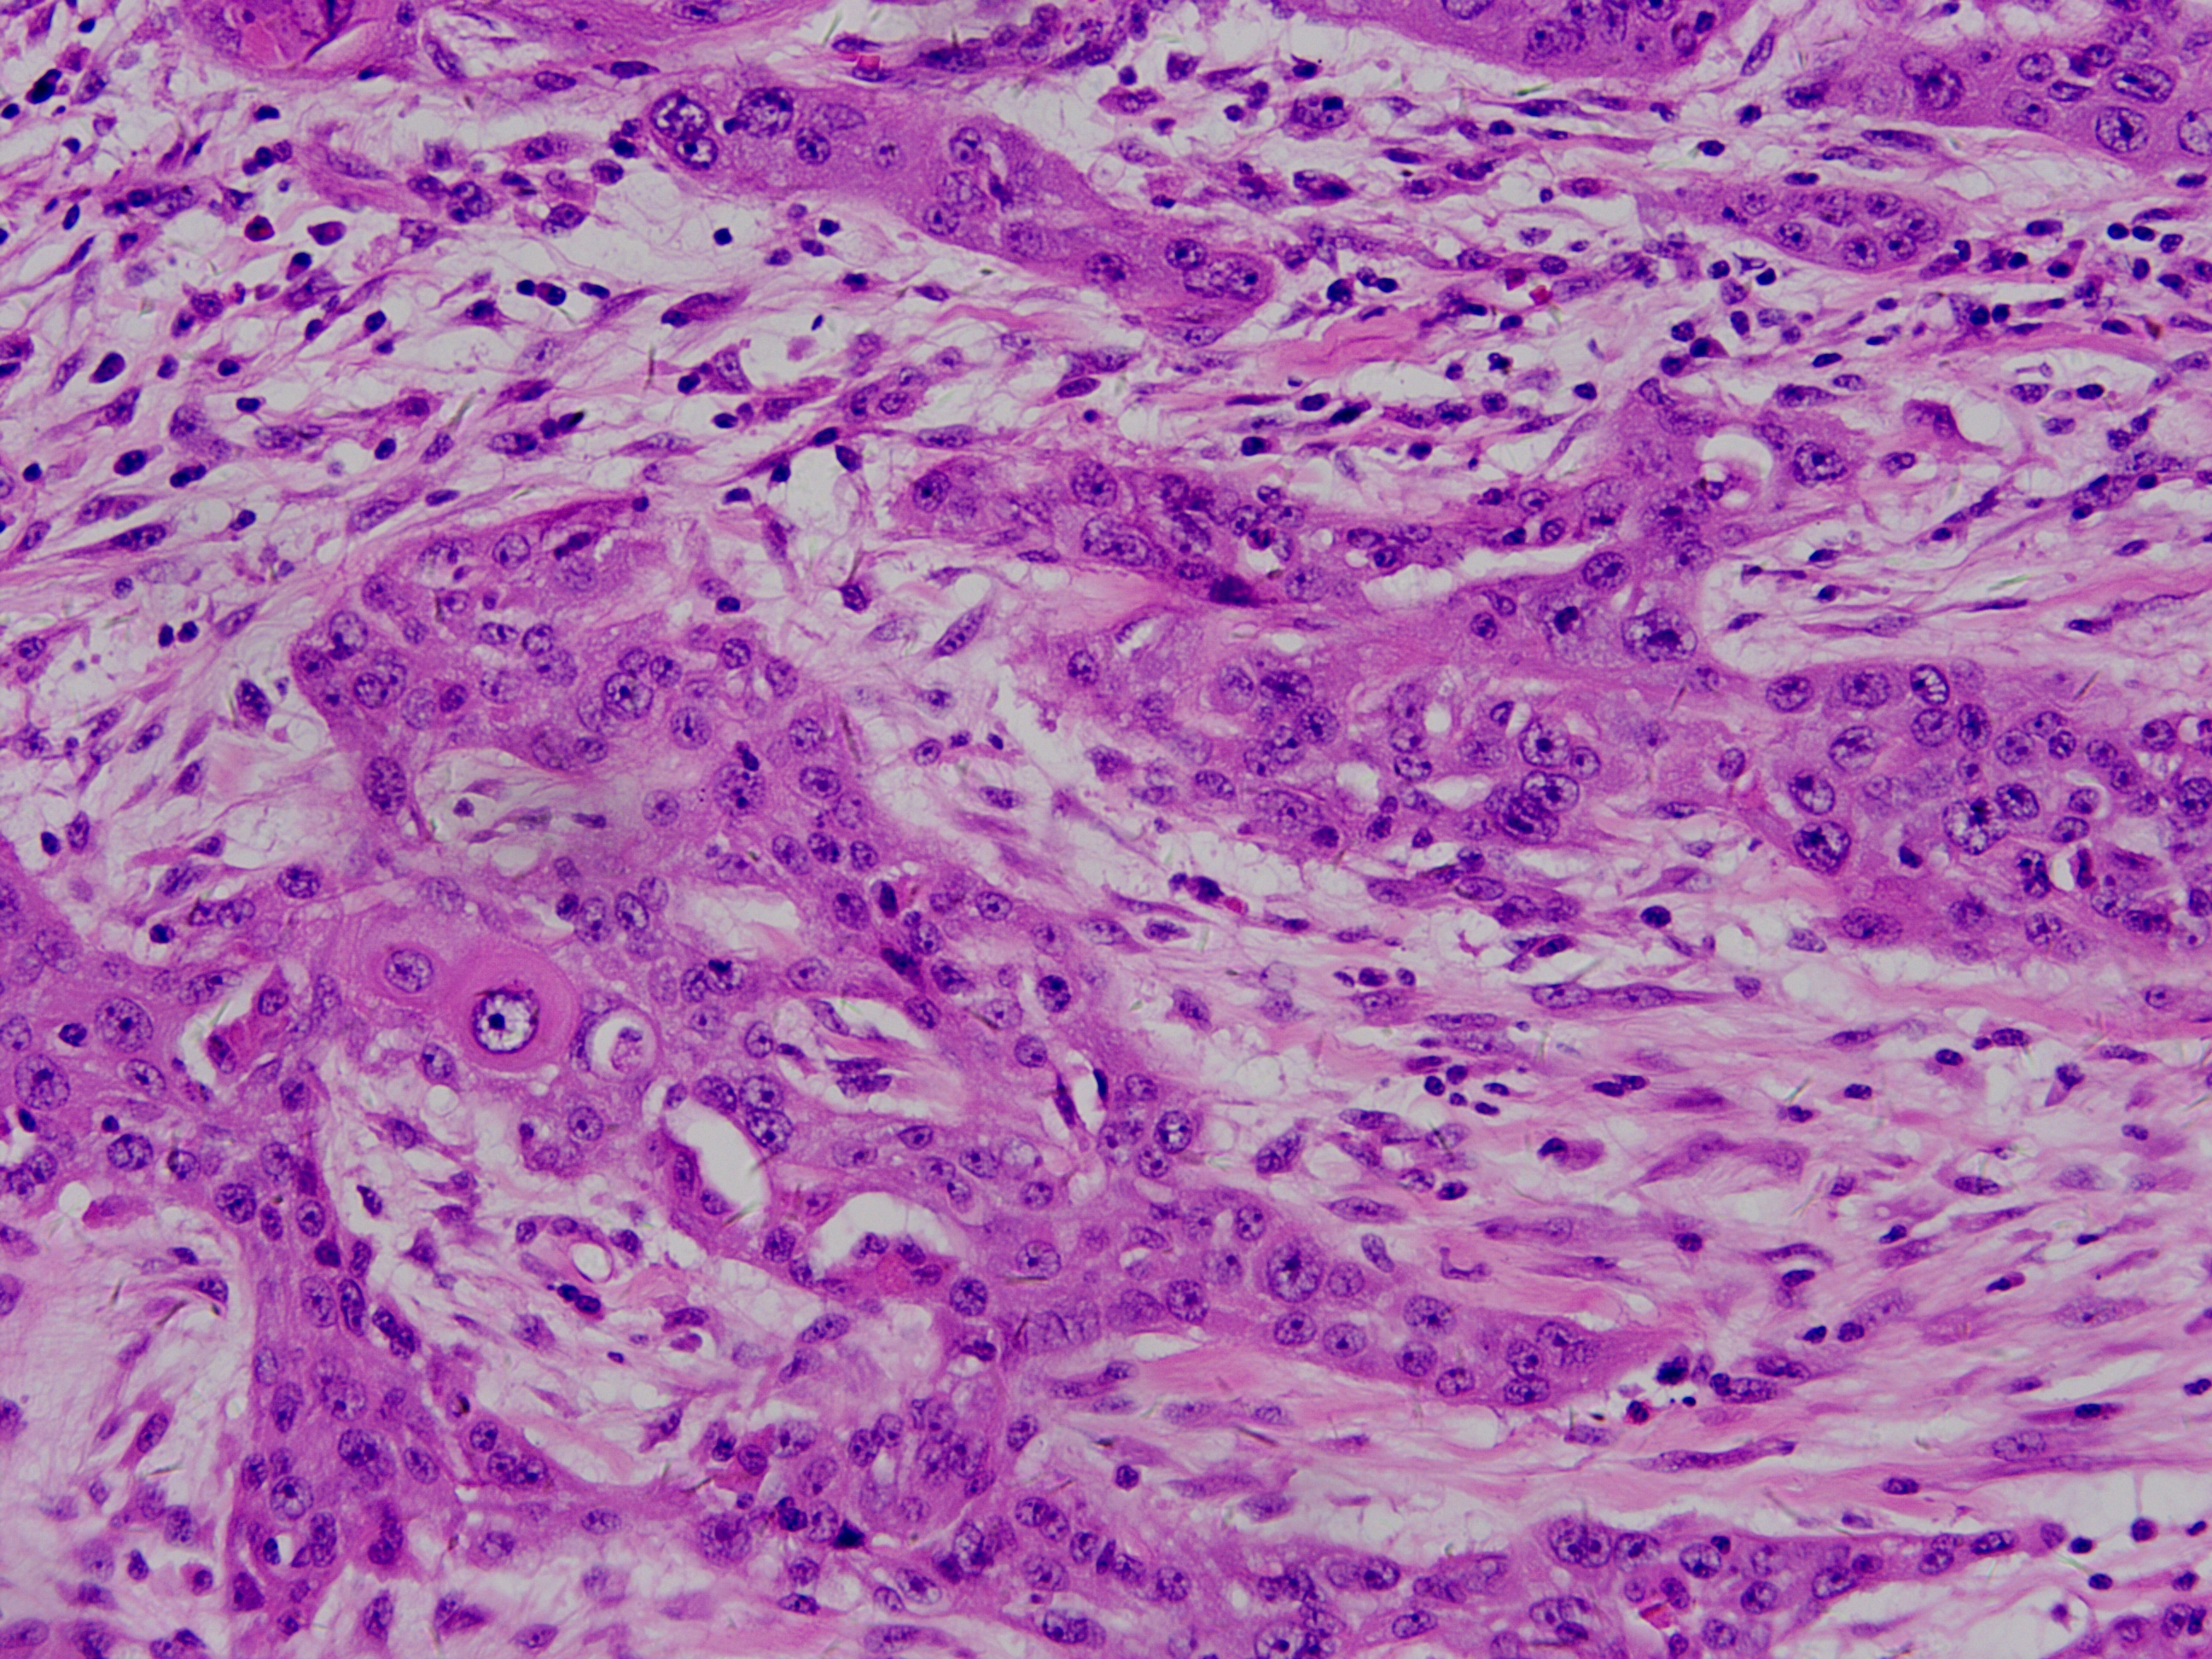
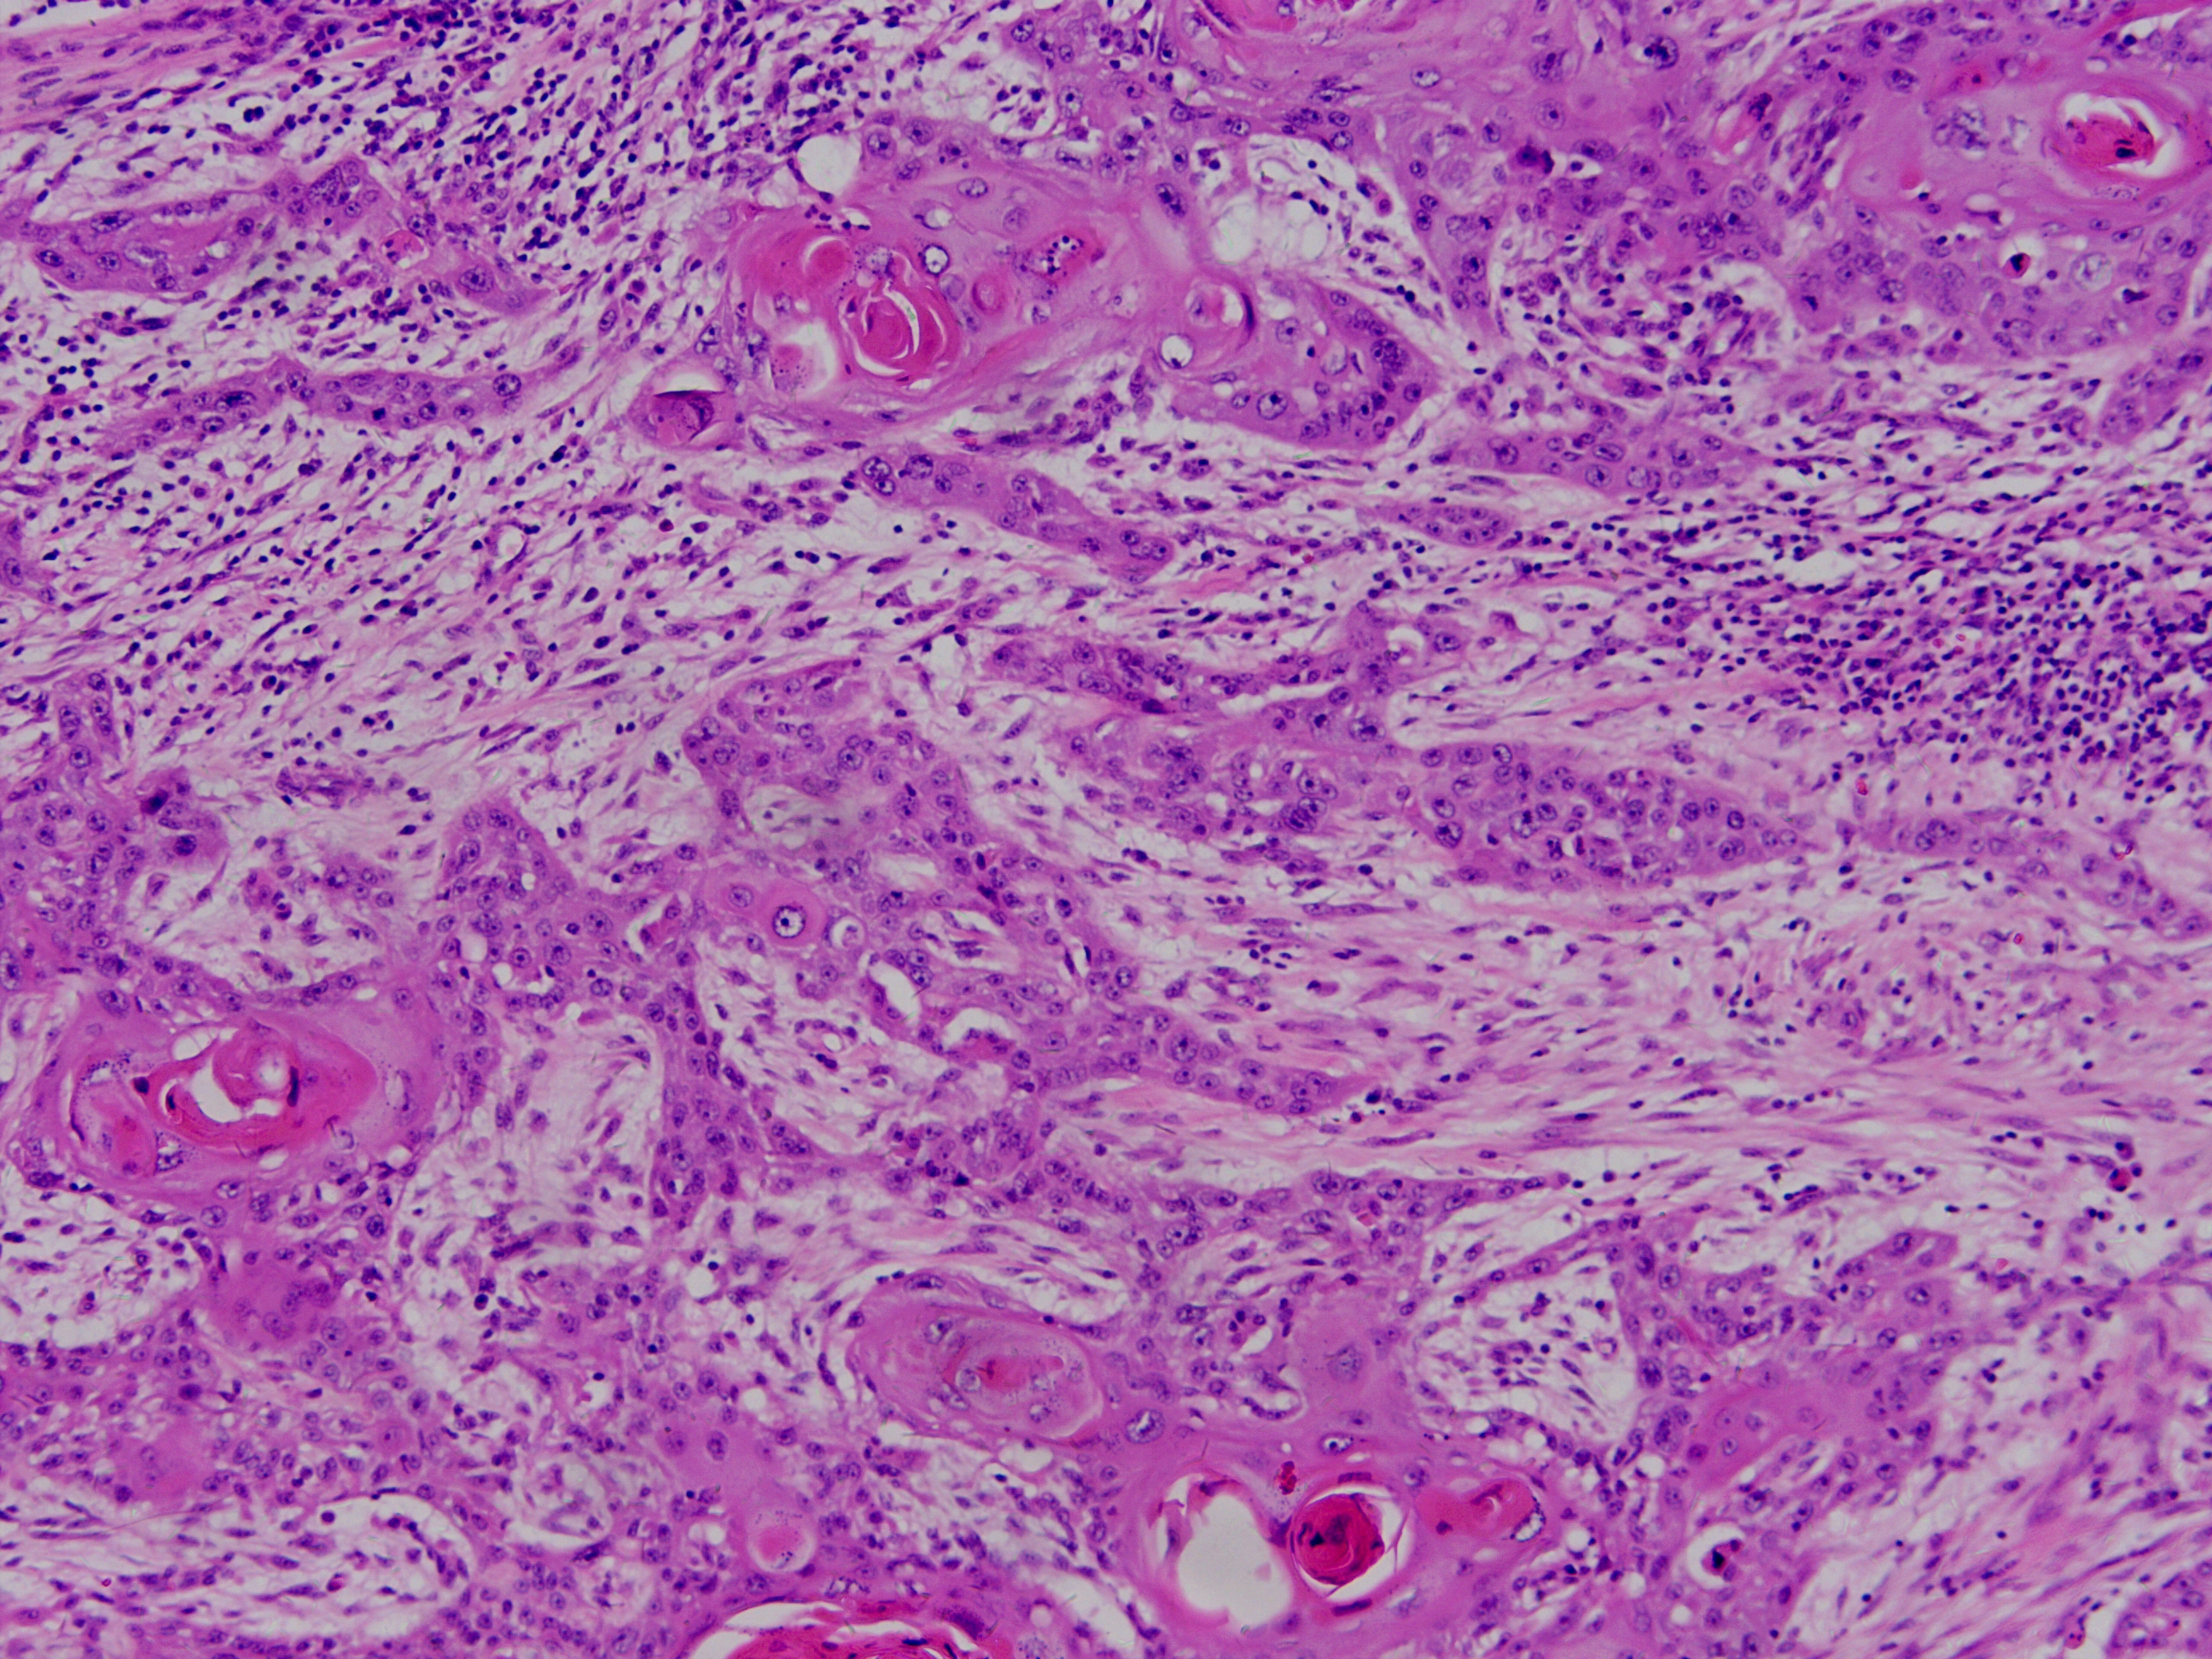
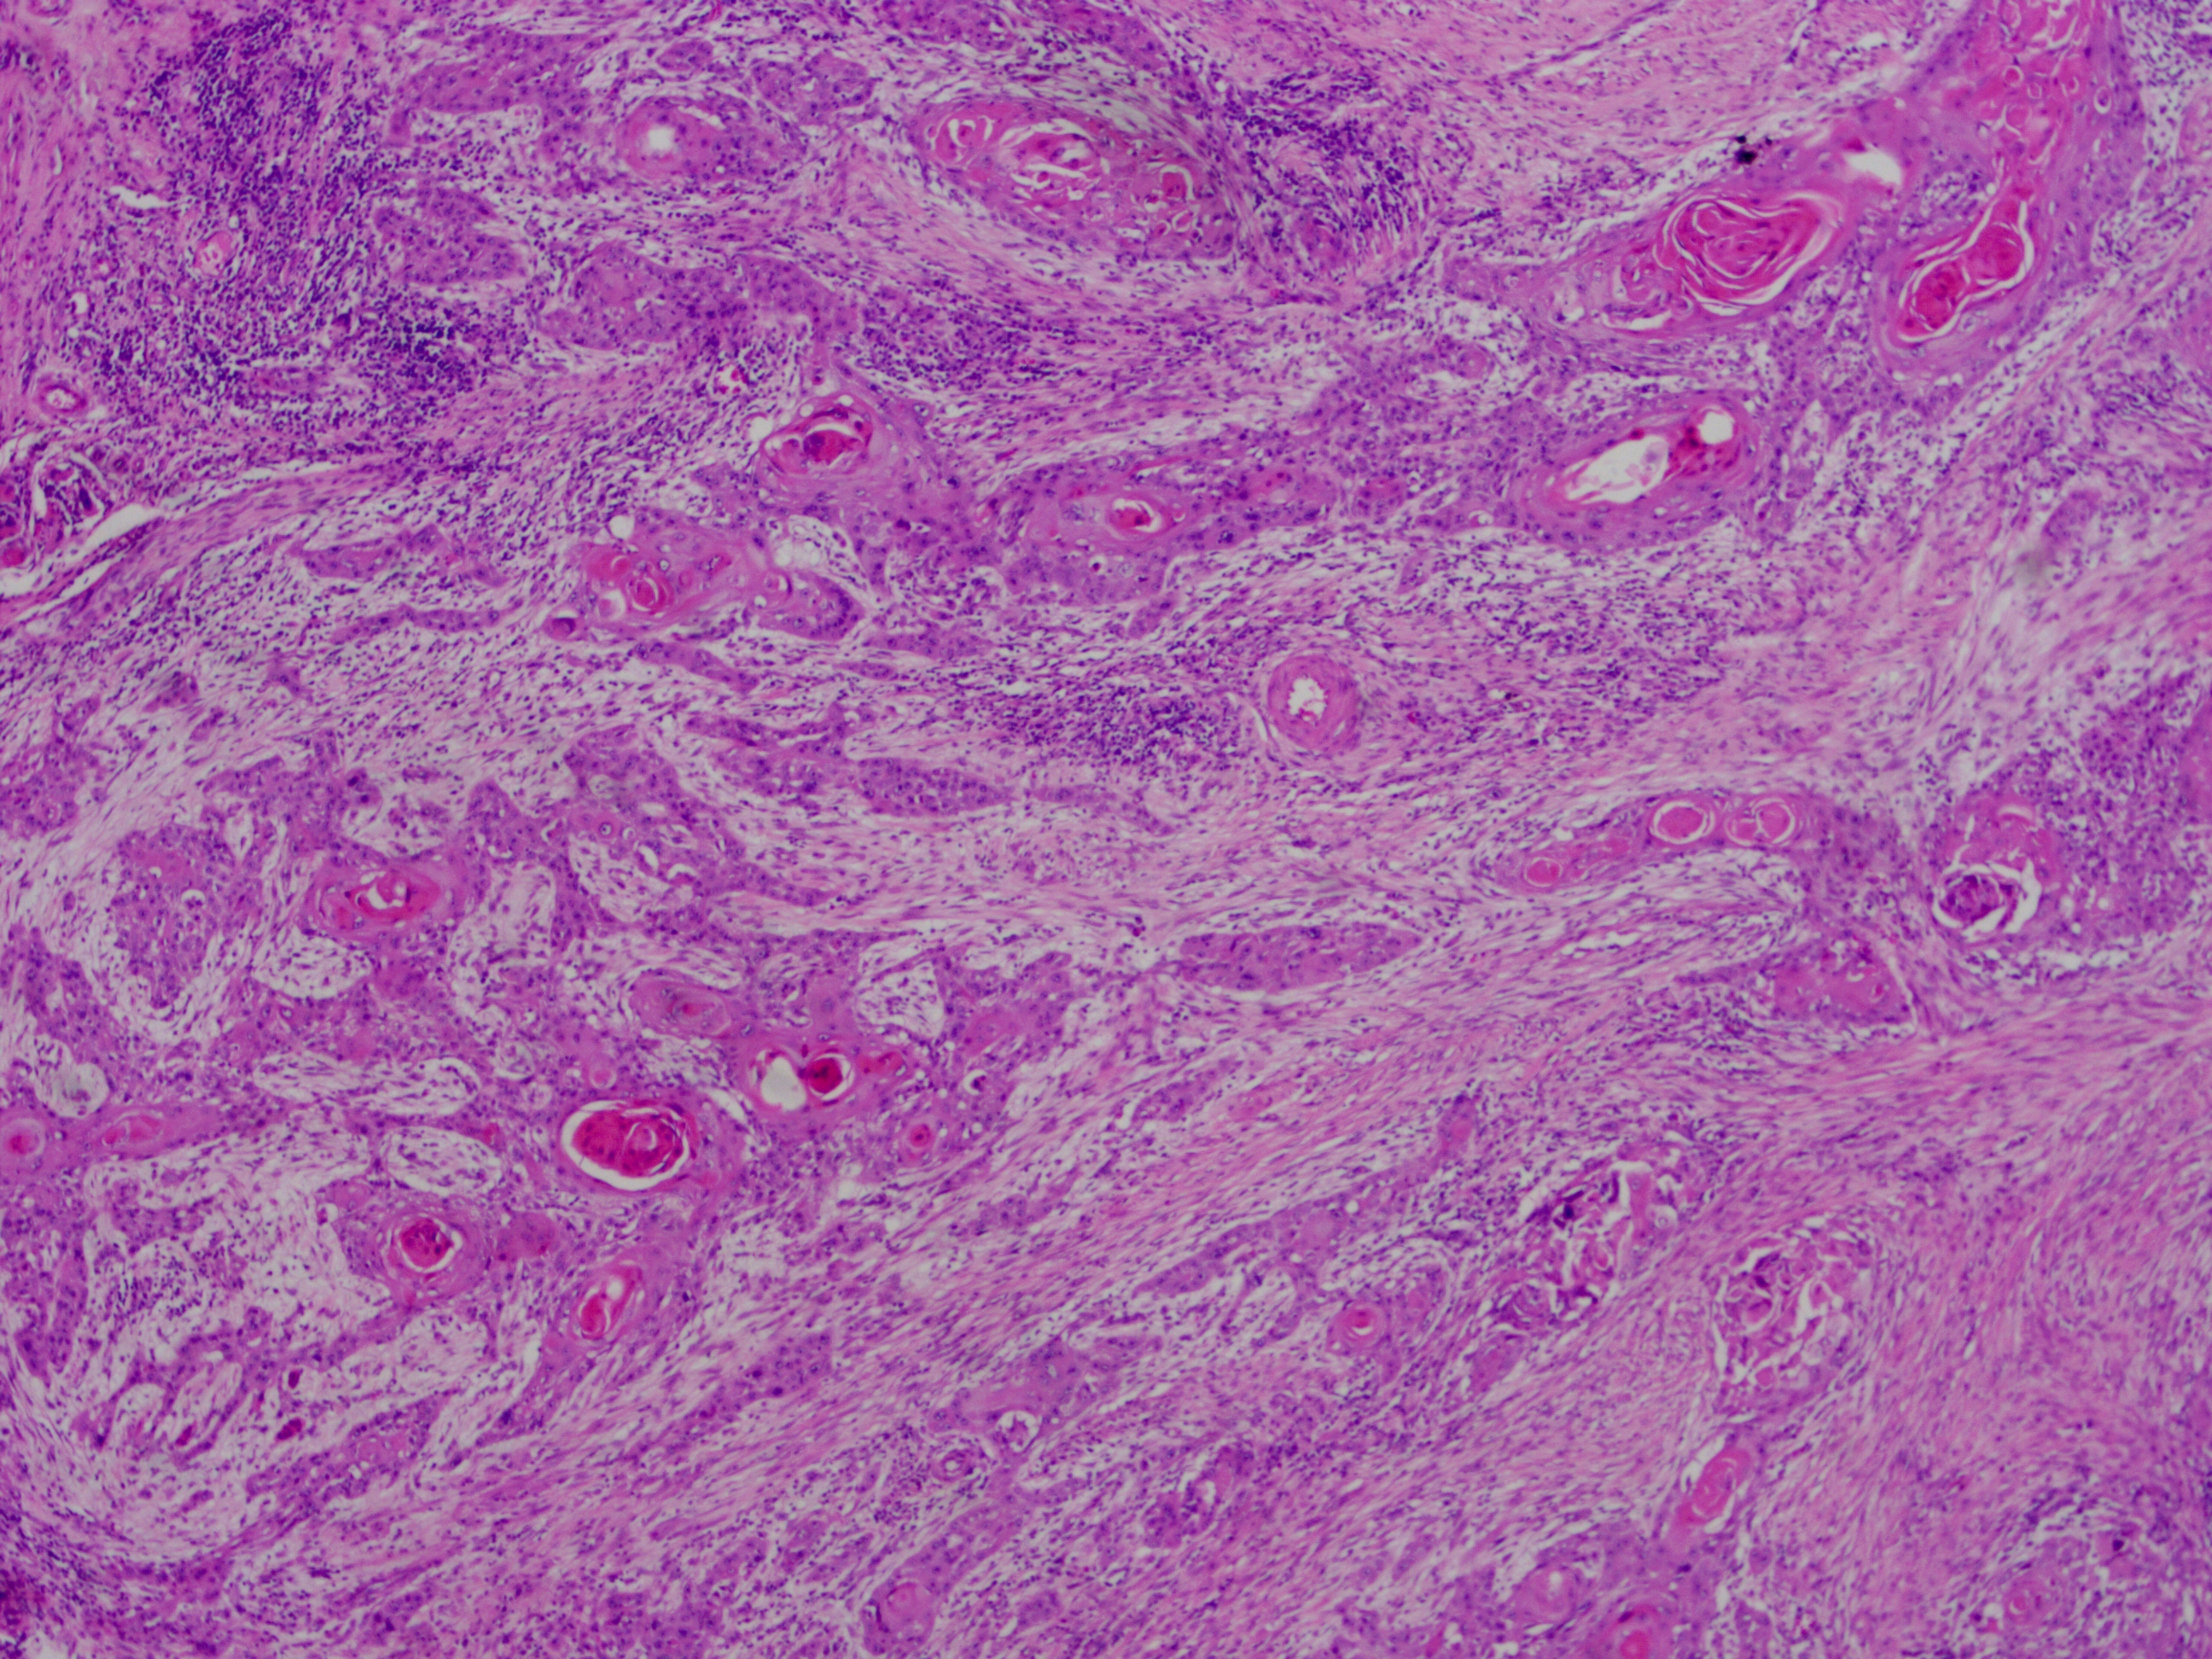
Hematoxylin and eosin section from the gingiva or jaw, with the tumor core photographed through the microscope with objectives of 20×, 10× and 4×, in that order.
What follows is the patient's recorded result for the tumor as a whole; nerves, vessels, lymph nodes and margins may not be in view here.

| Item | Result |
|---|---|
| Diagnosis | oral squamous cell carcinoma |
| Differentiation | poorly differentiated |
| Vascular invasion | none recorded |
| Perineural invasion (PNI) | yes |
| Metastasis to head and neck lymph nodes | yes |
| Resection margin | negative |